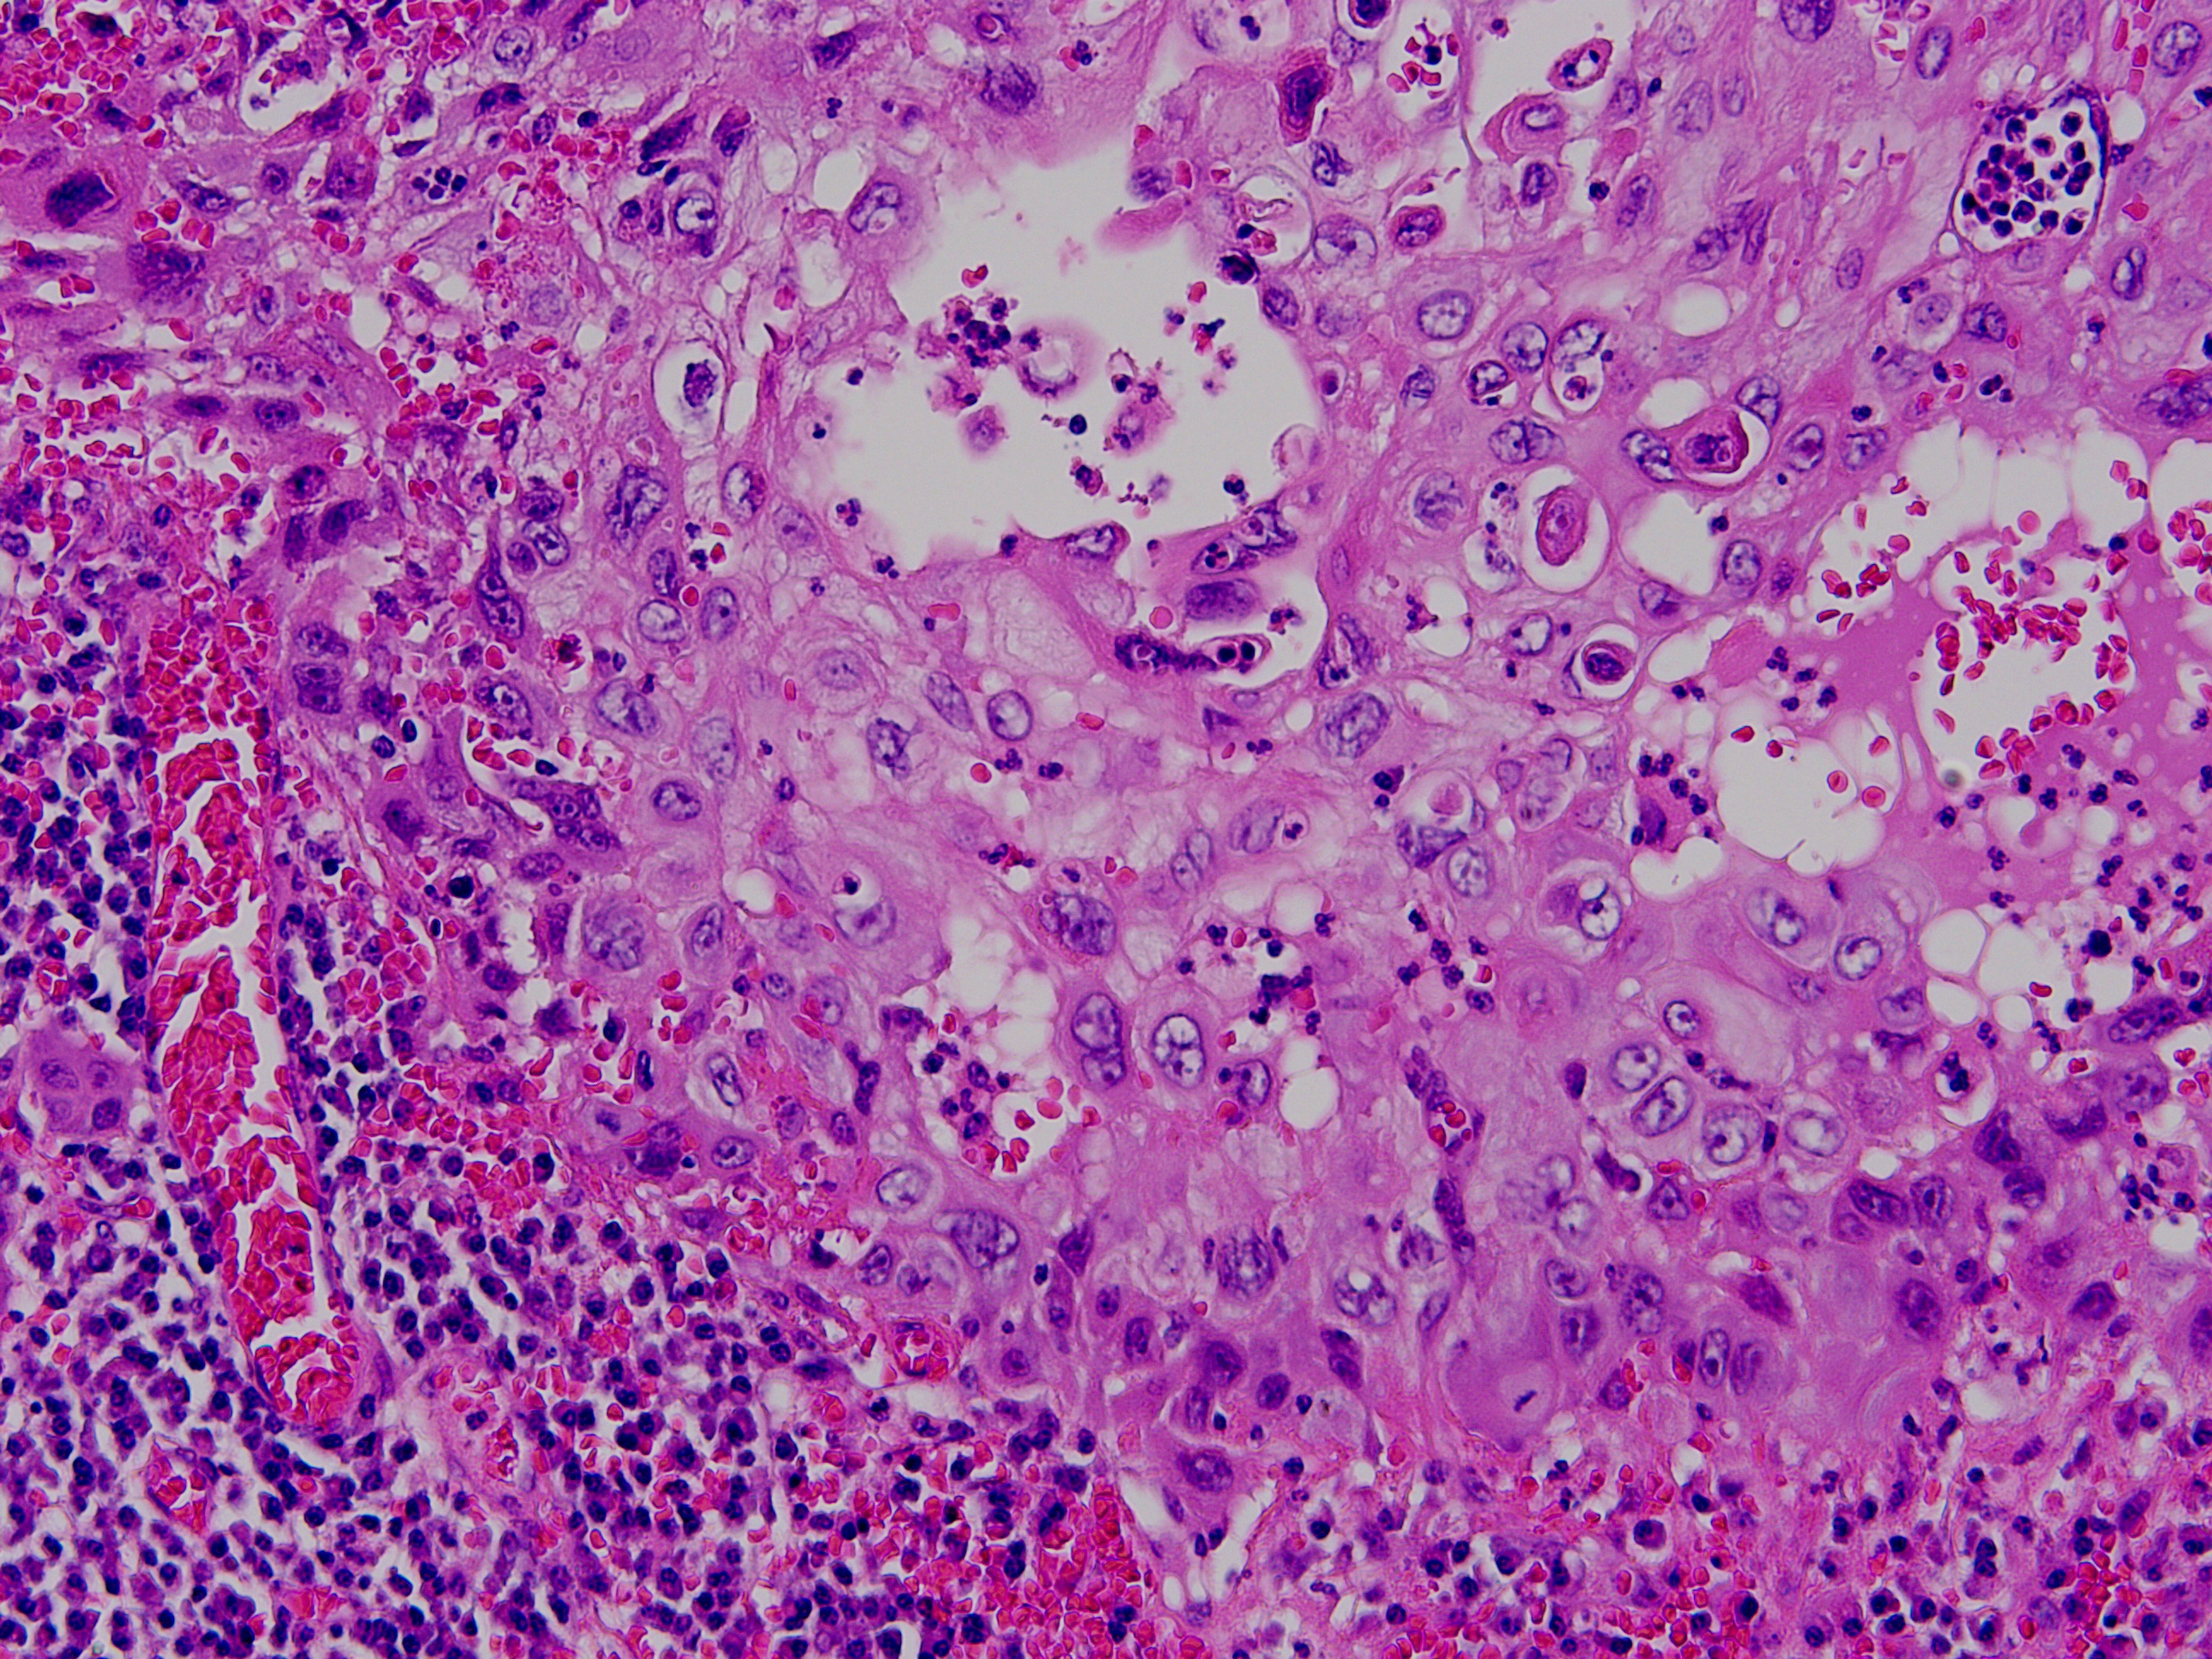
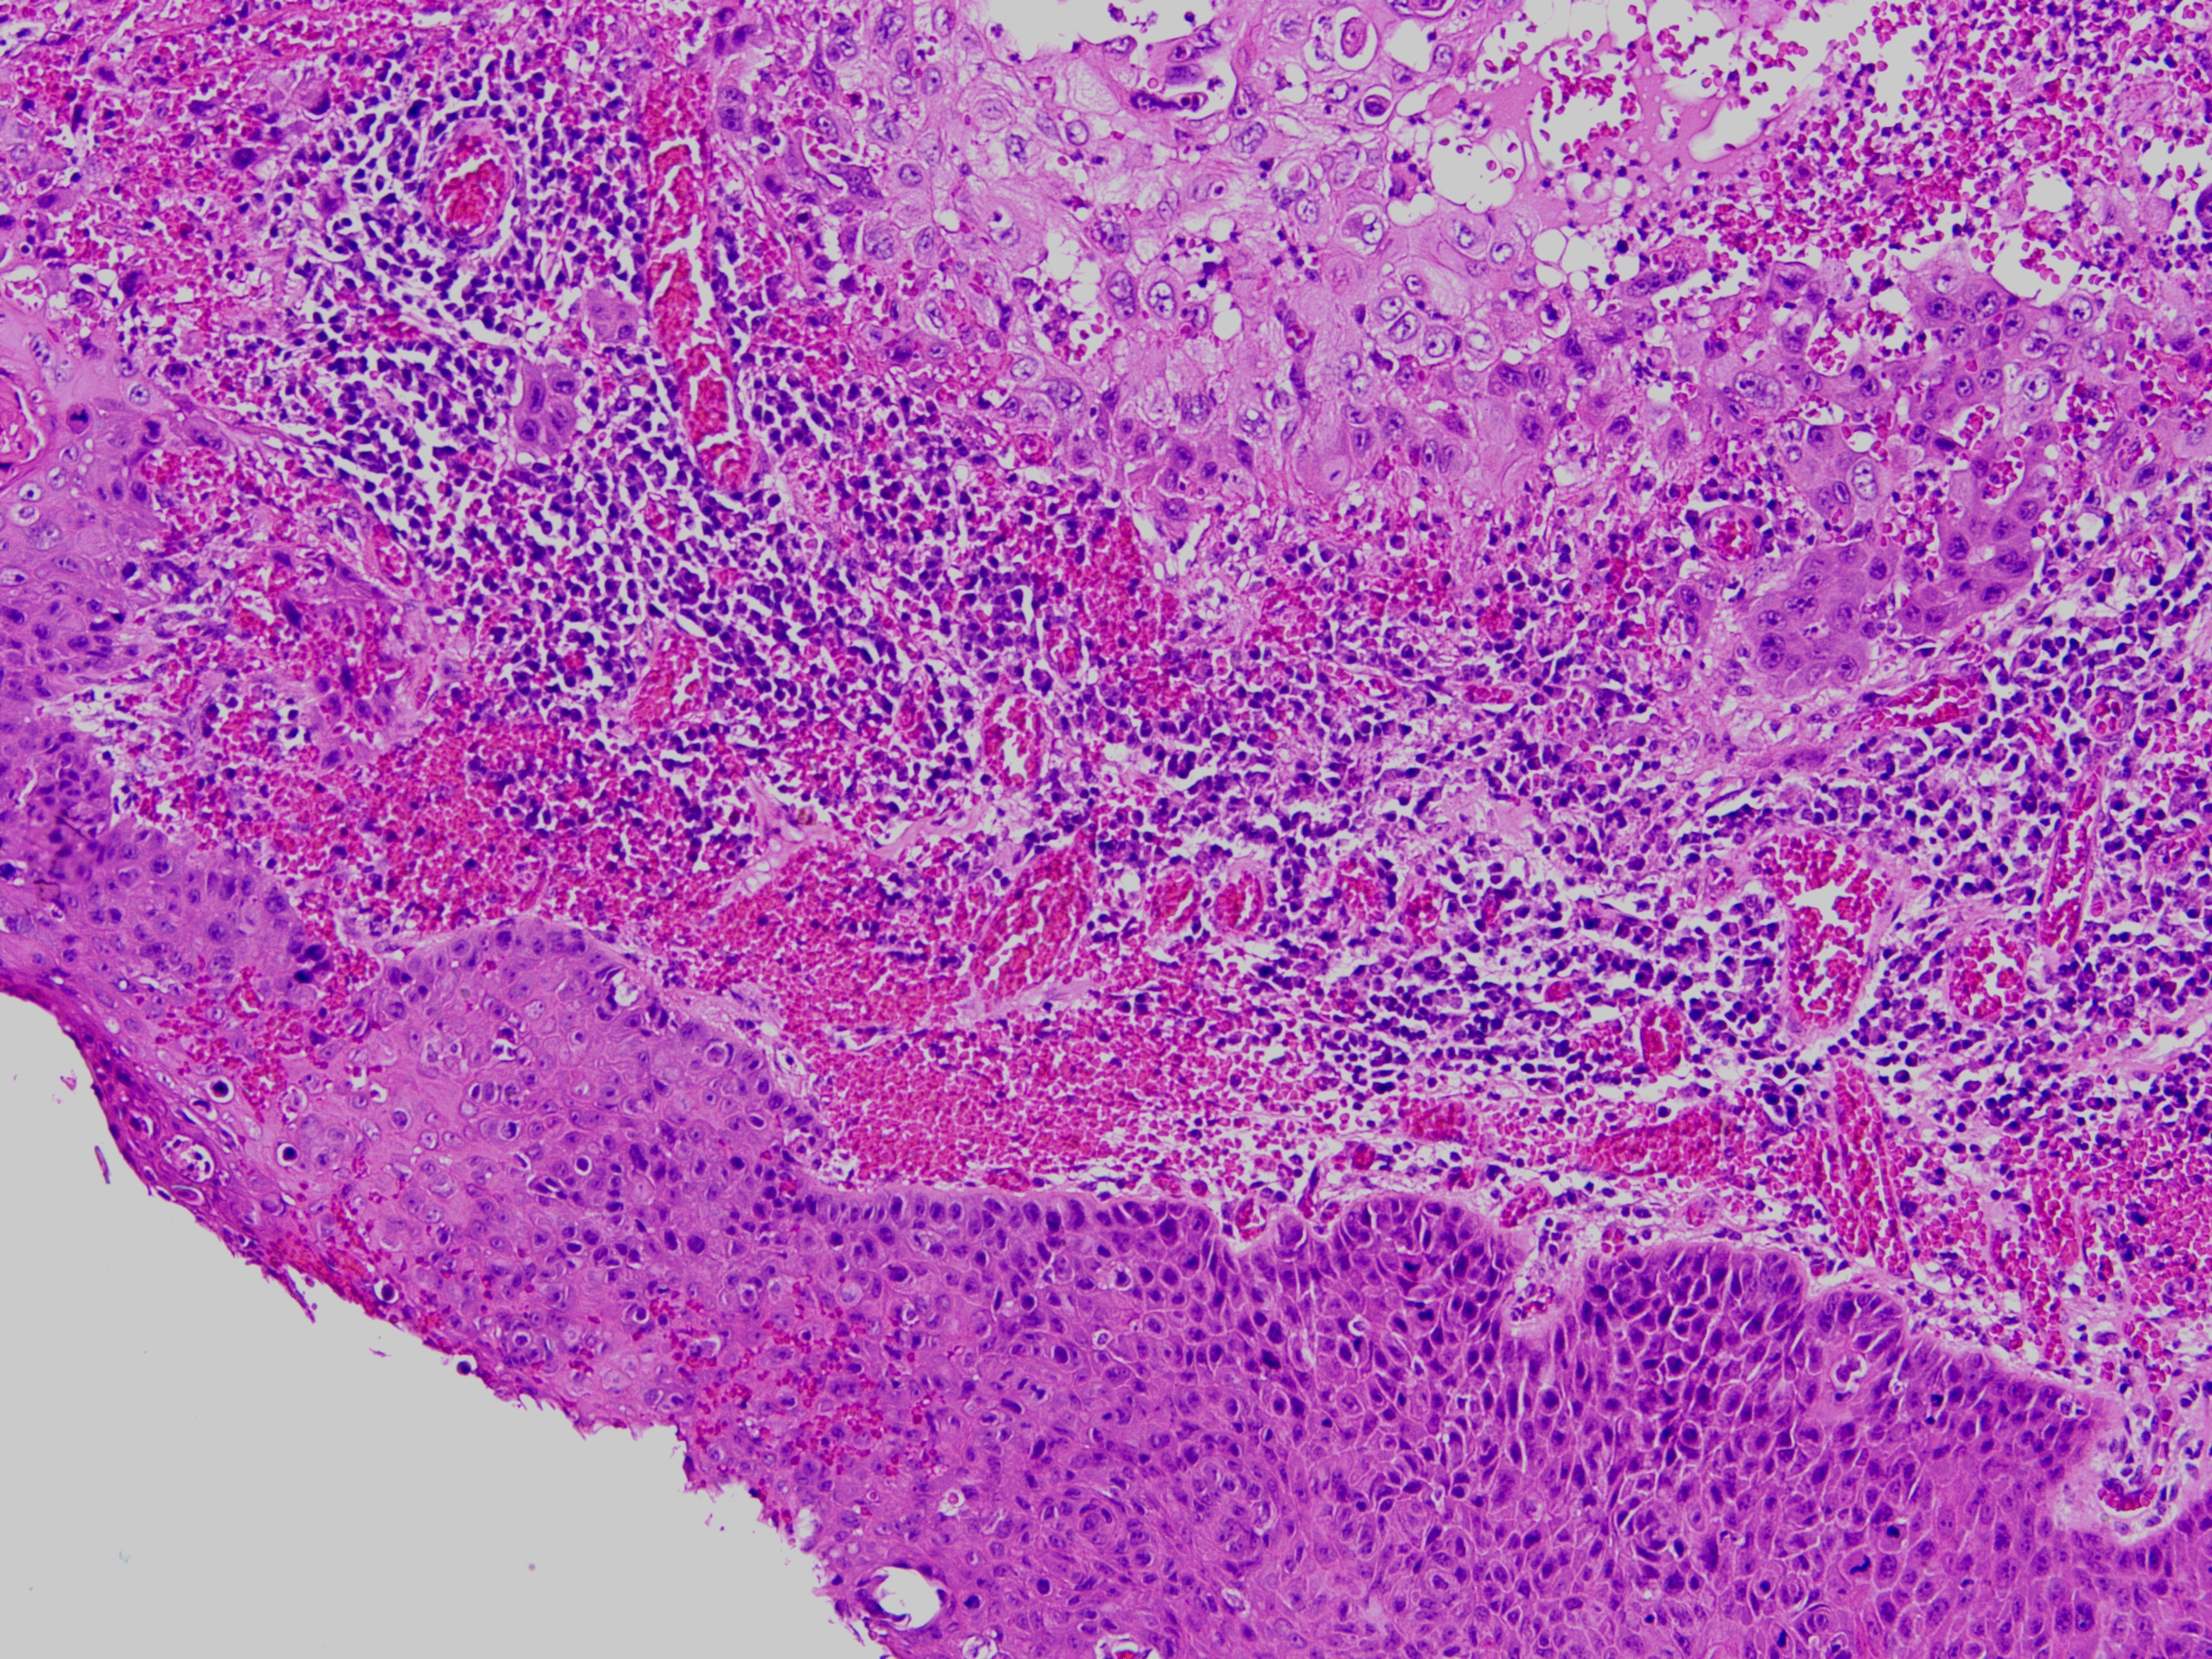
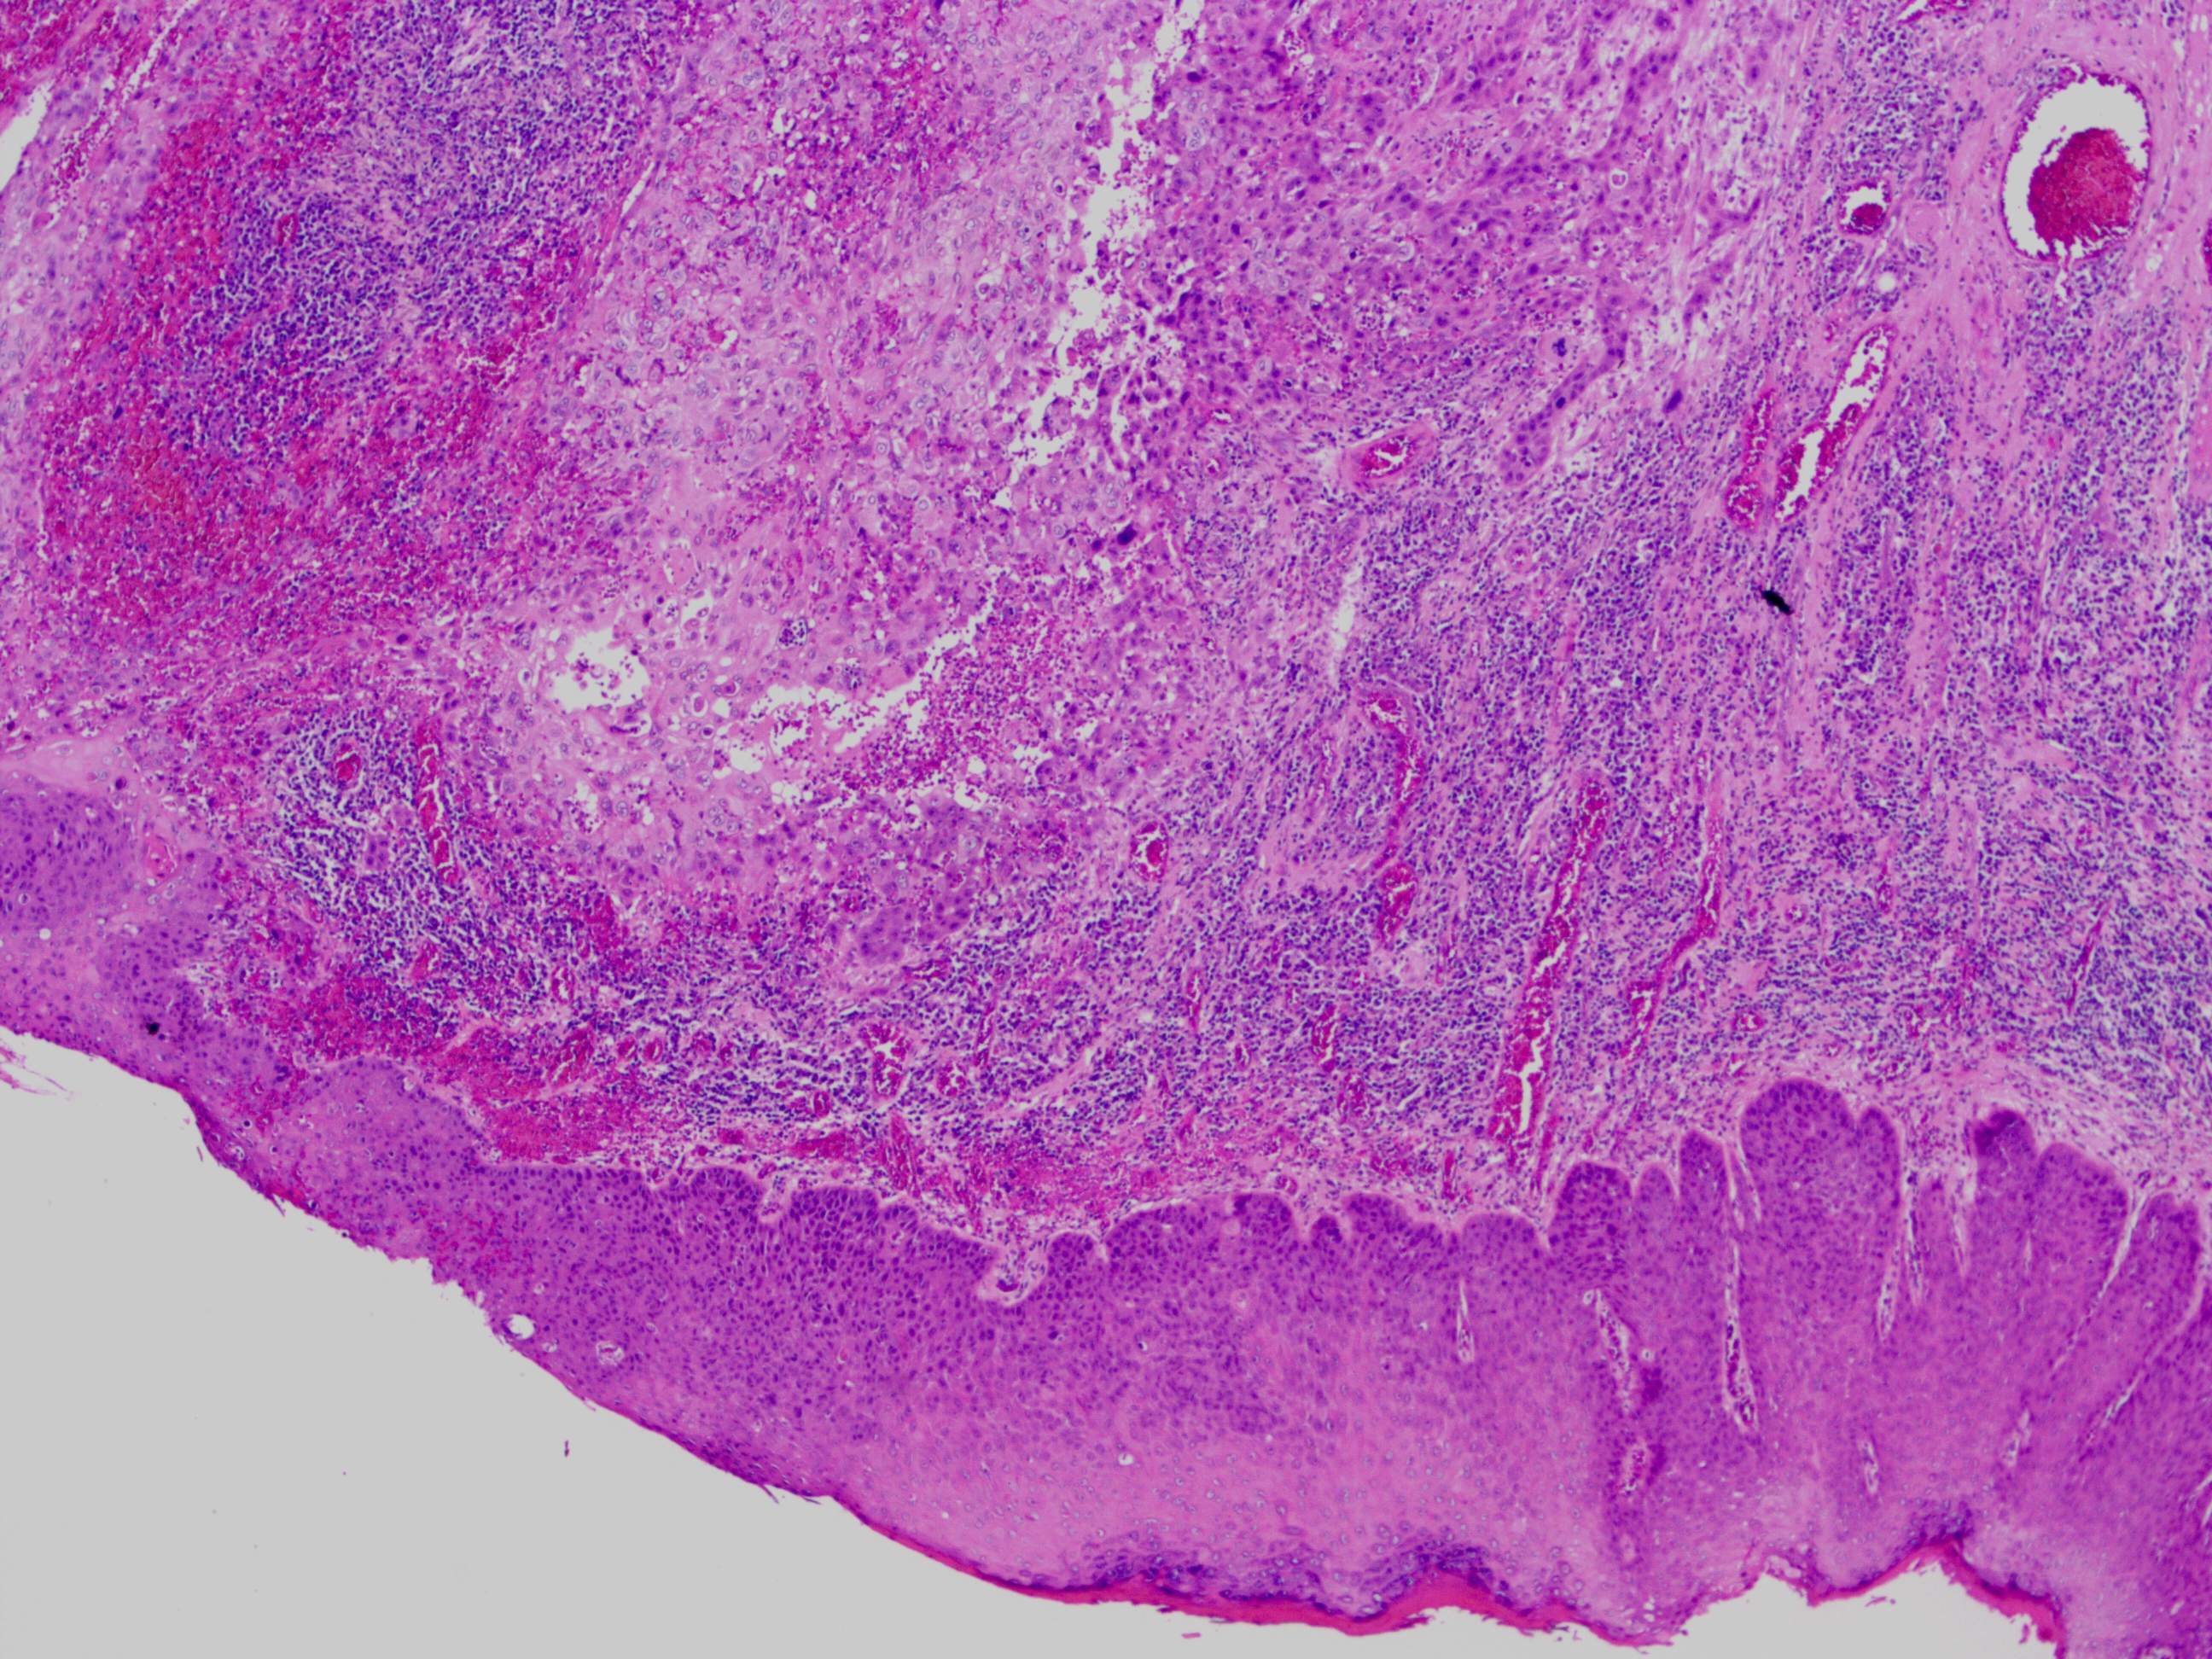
Hematoxylin and eosin section from the gingiva or jaw, with the tumor photographed through the microscope with objectives of 20×, 10× and 4×, in that order.
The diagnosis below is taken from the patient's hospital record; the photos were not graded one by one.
Pathology gave a diagnosis of moderately differentiated oral squamous cell carcinoma.